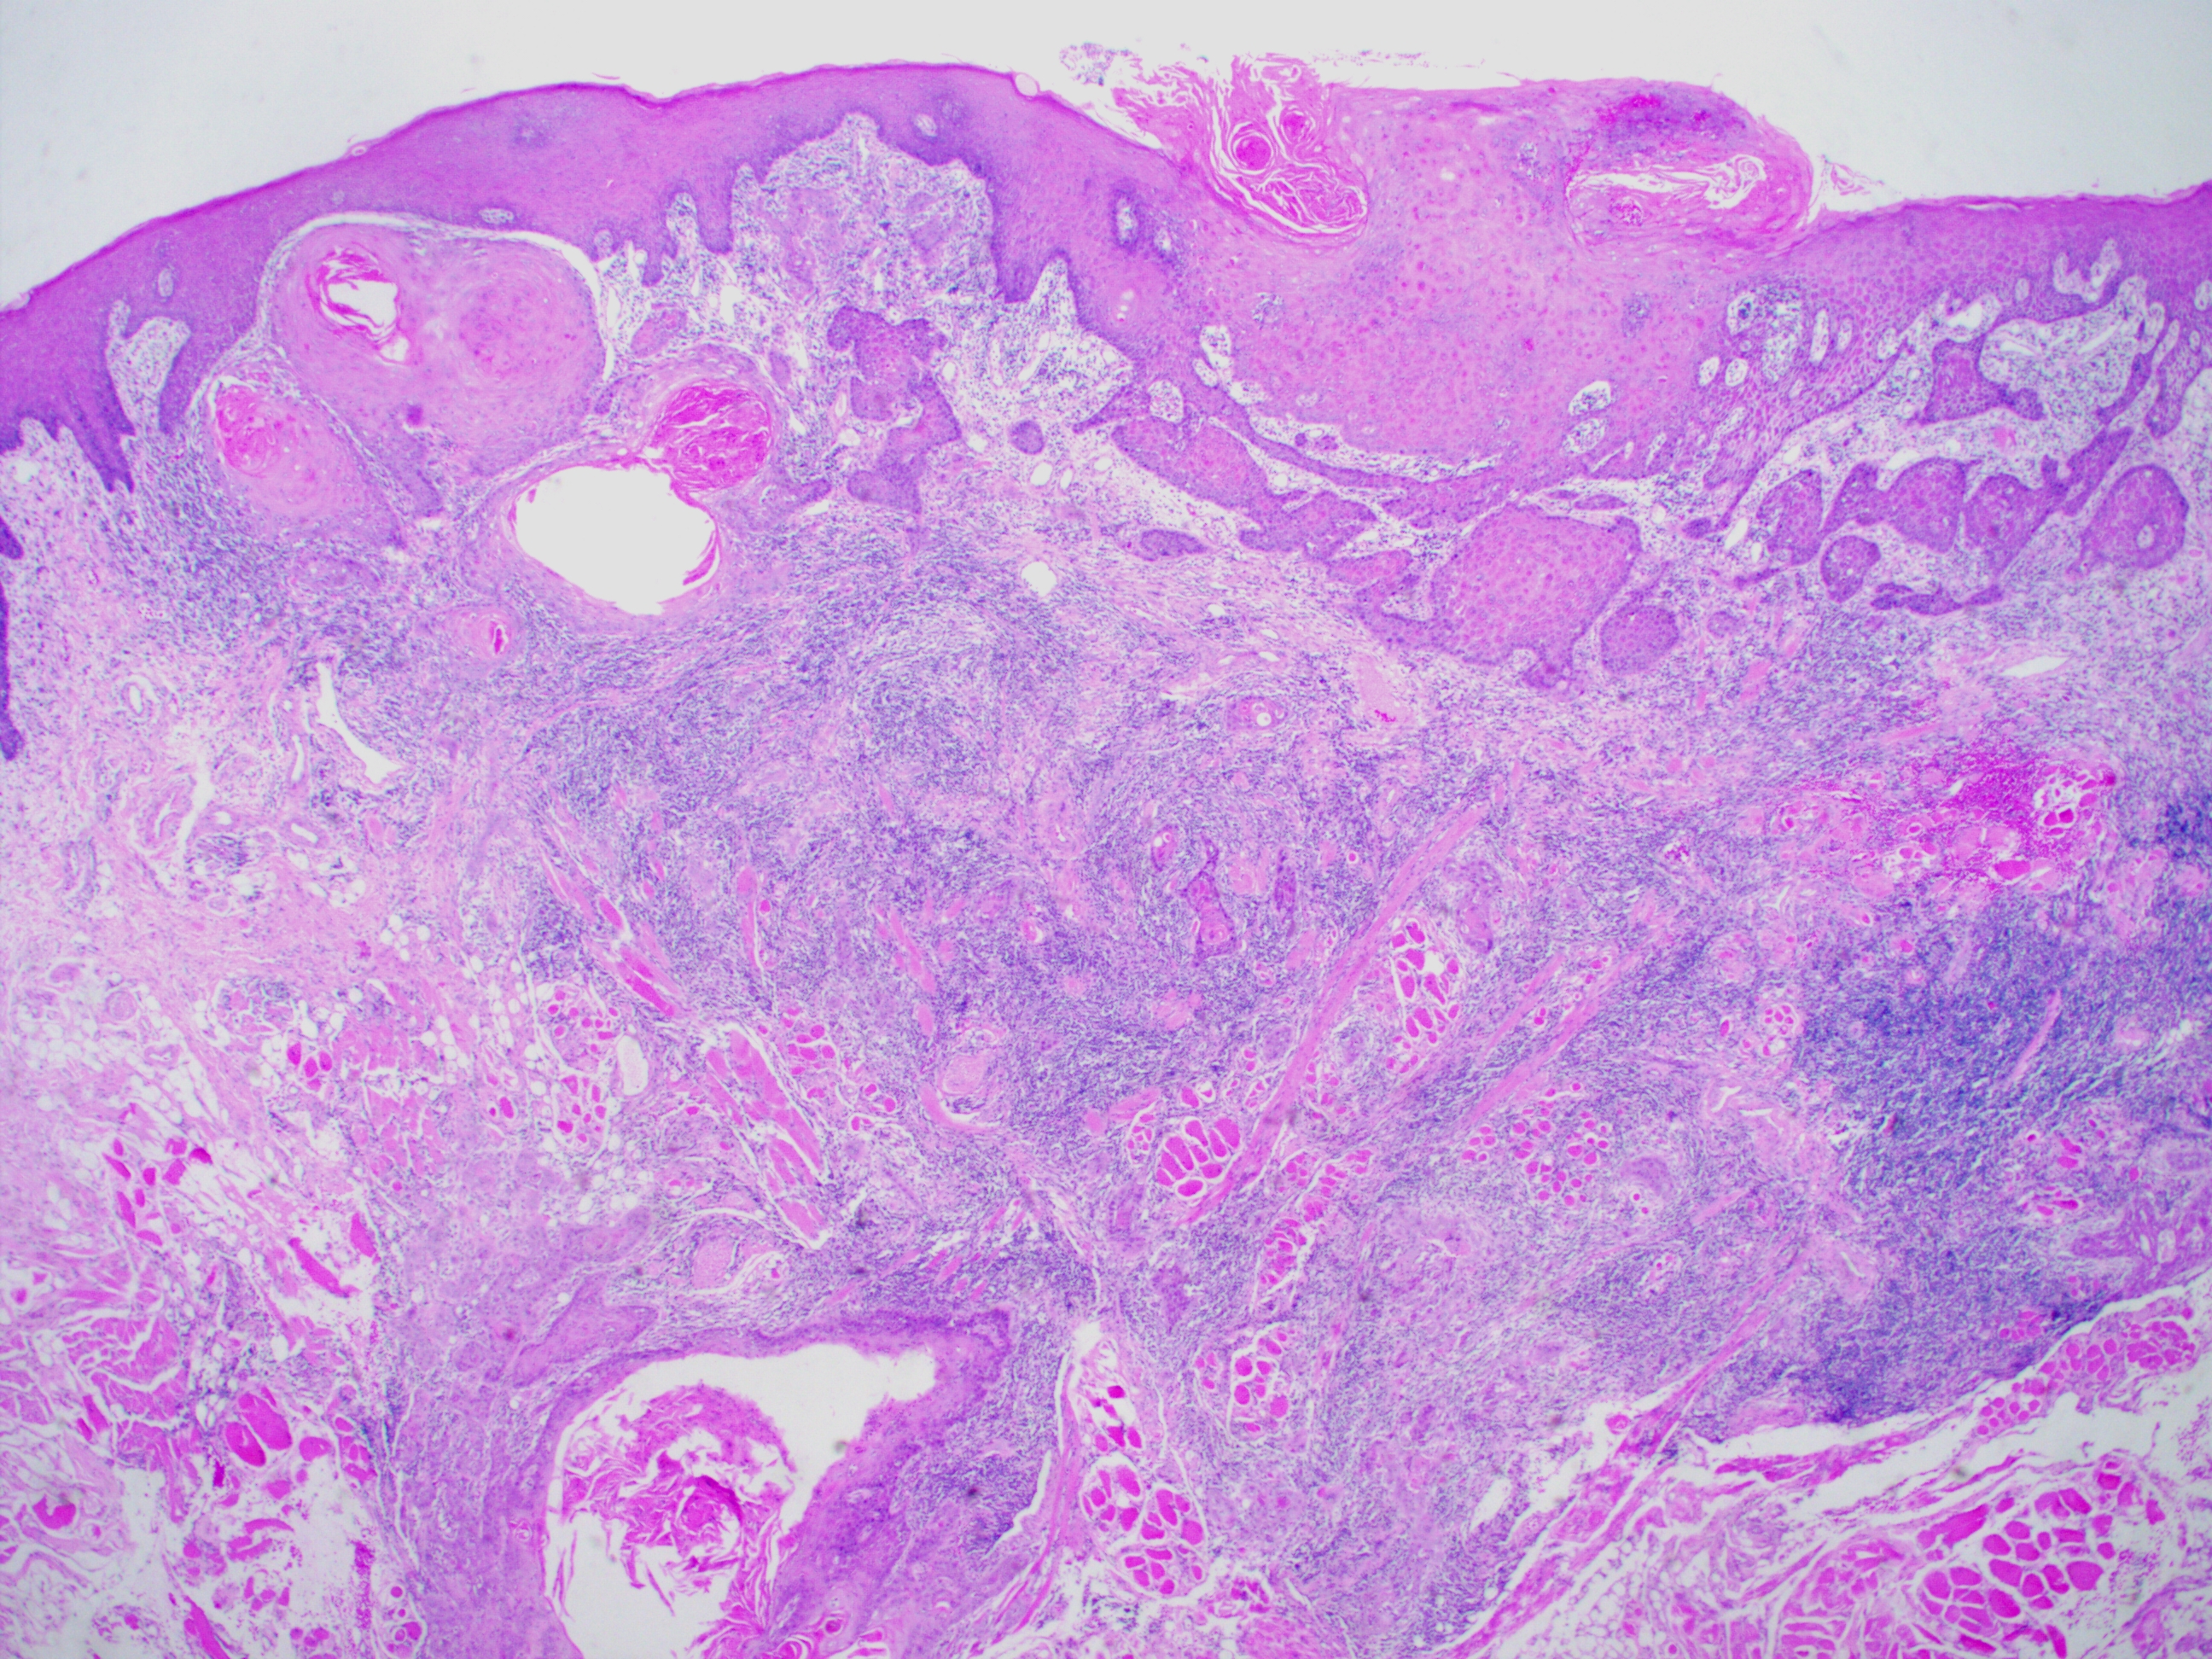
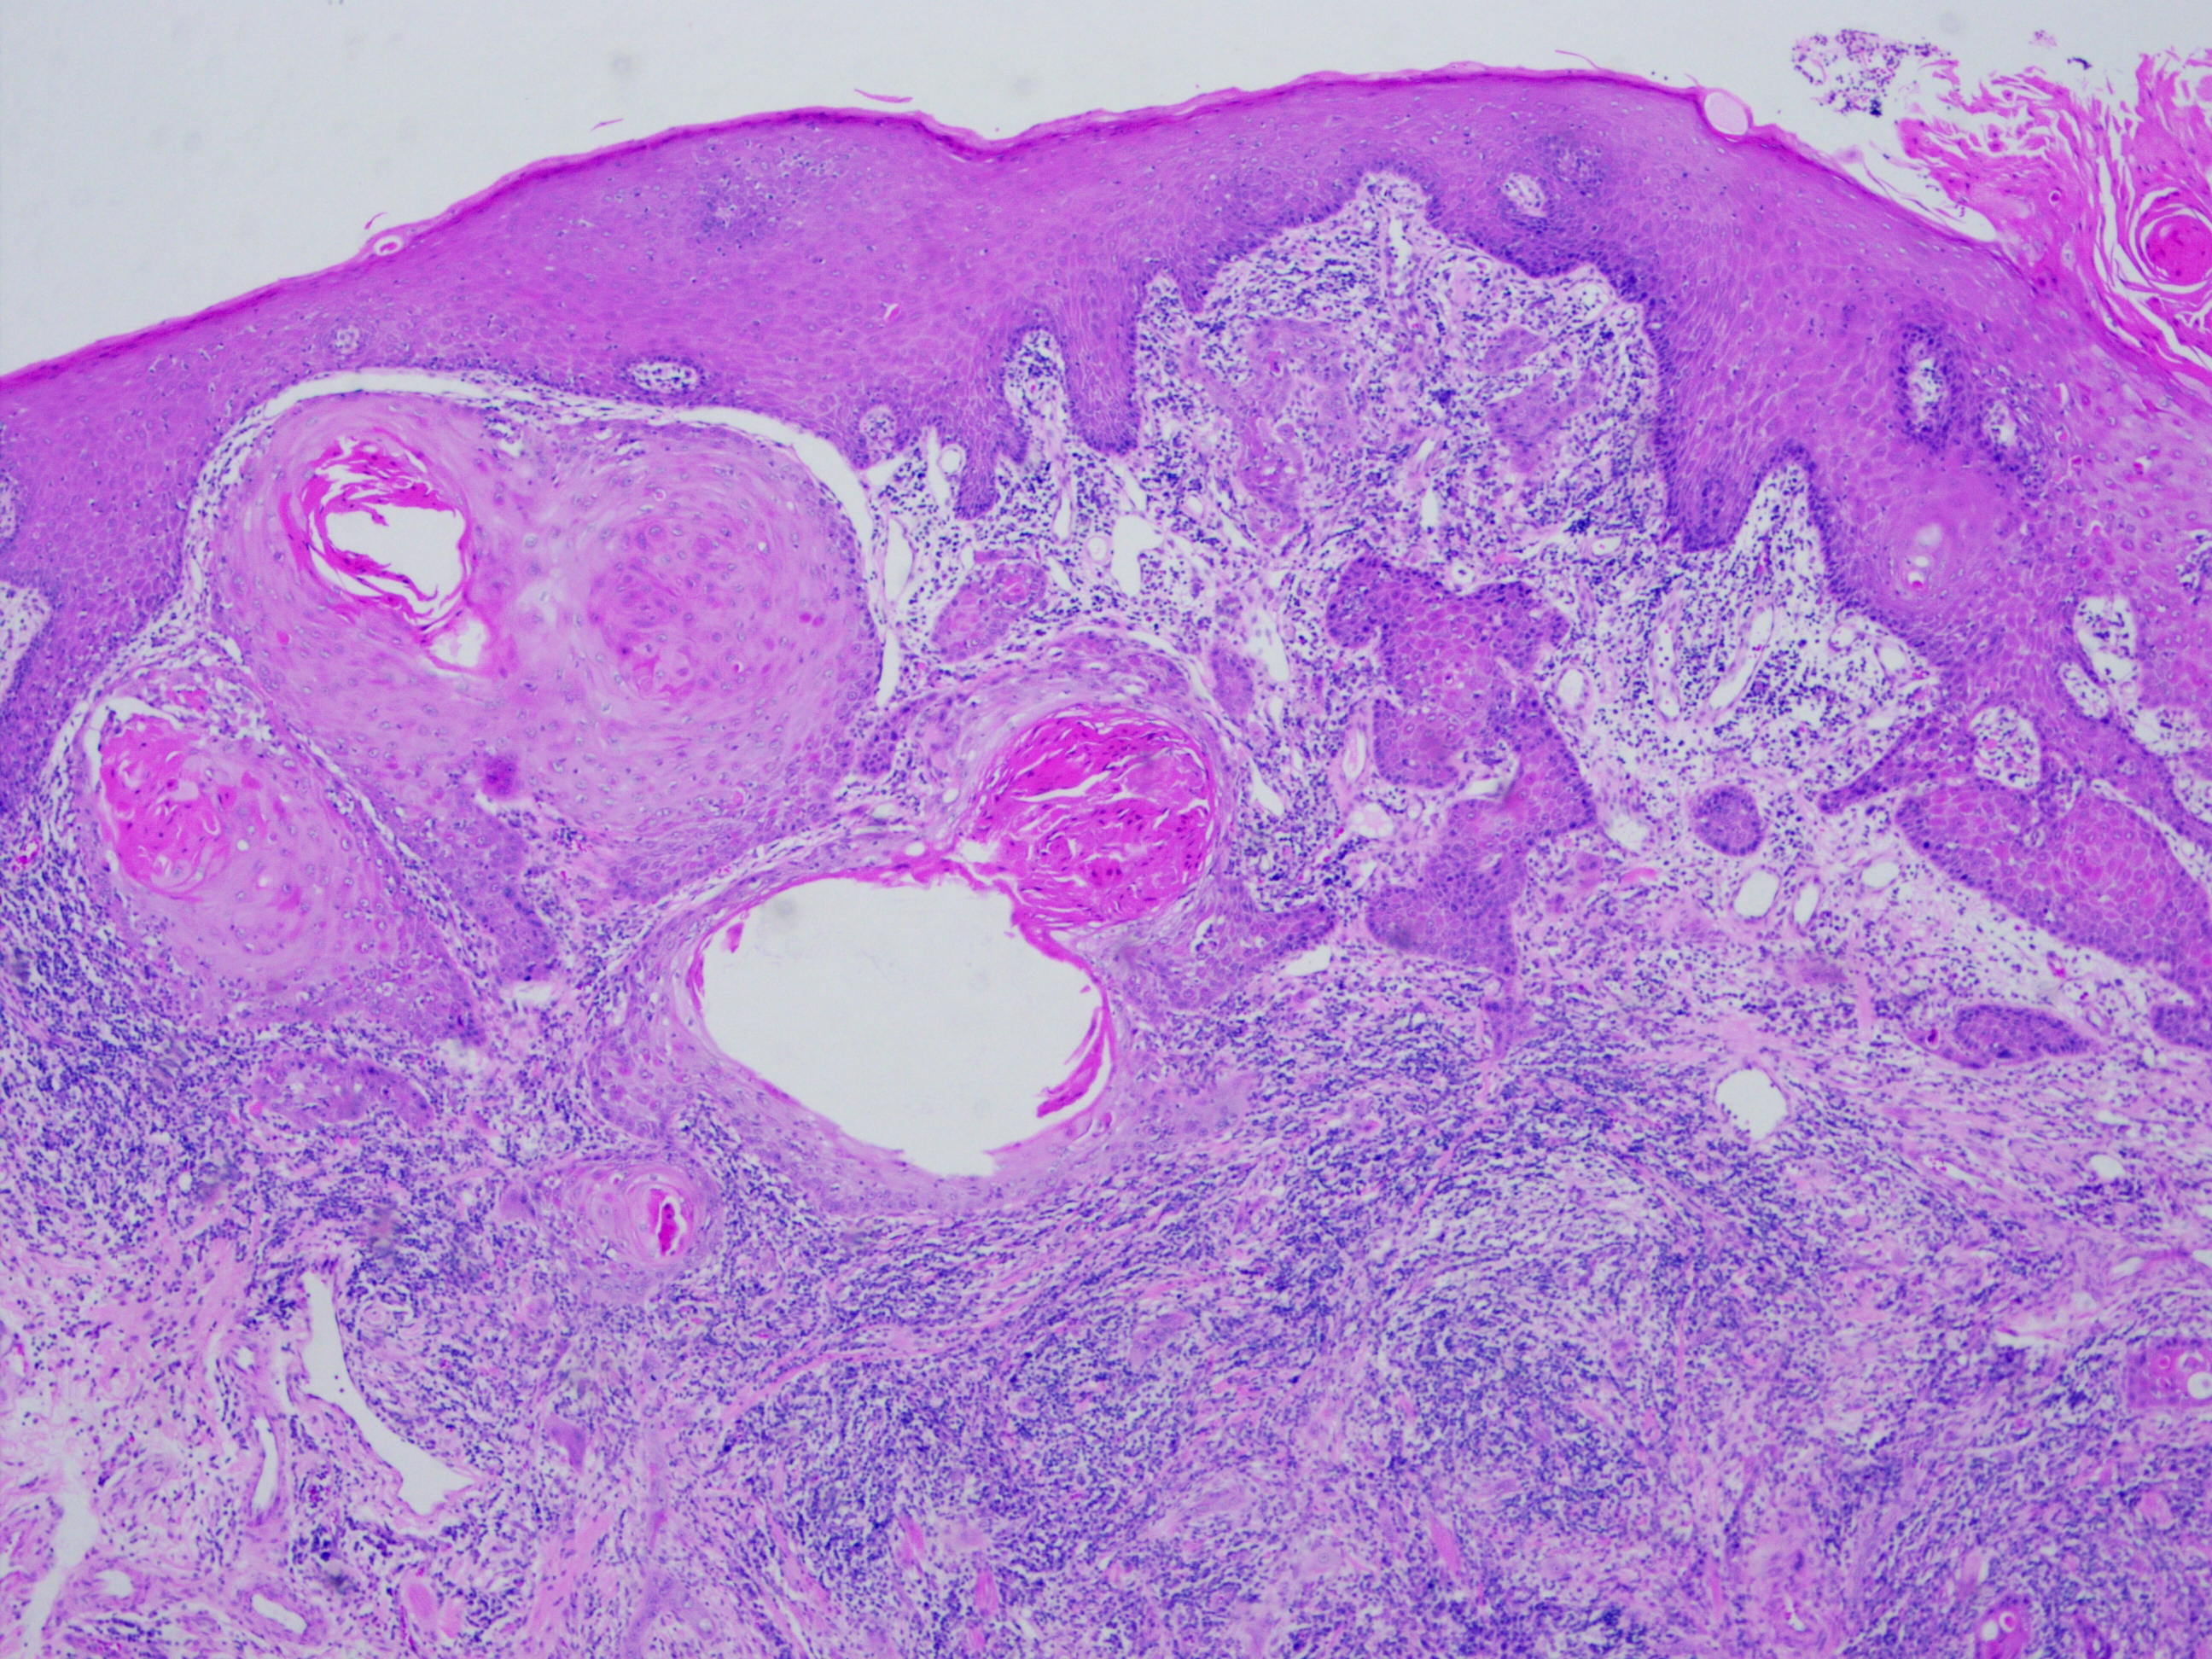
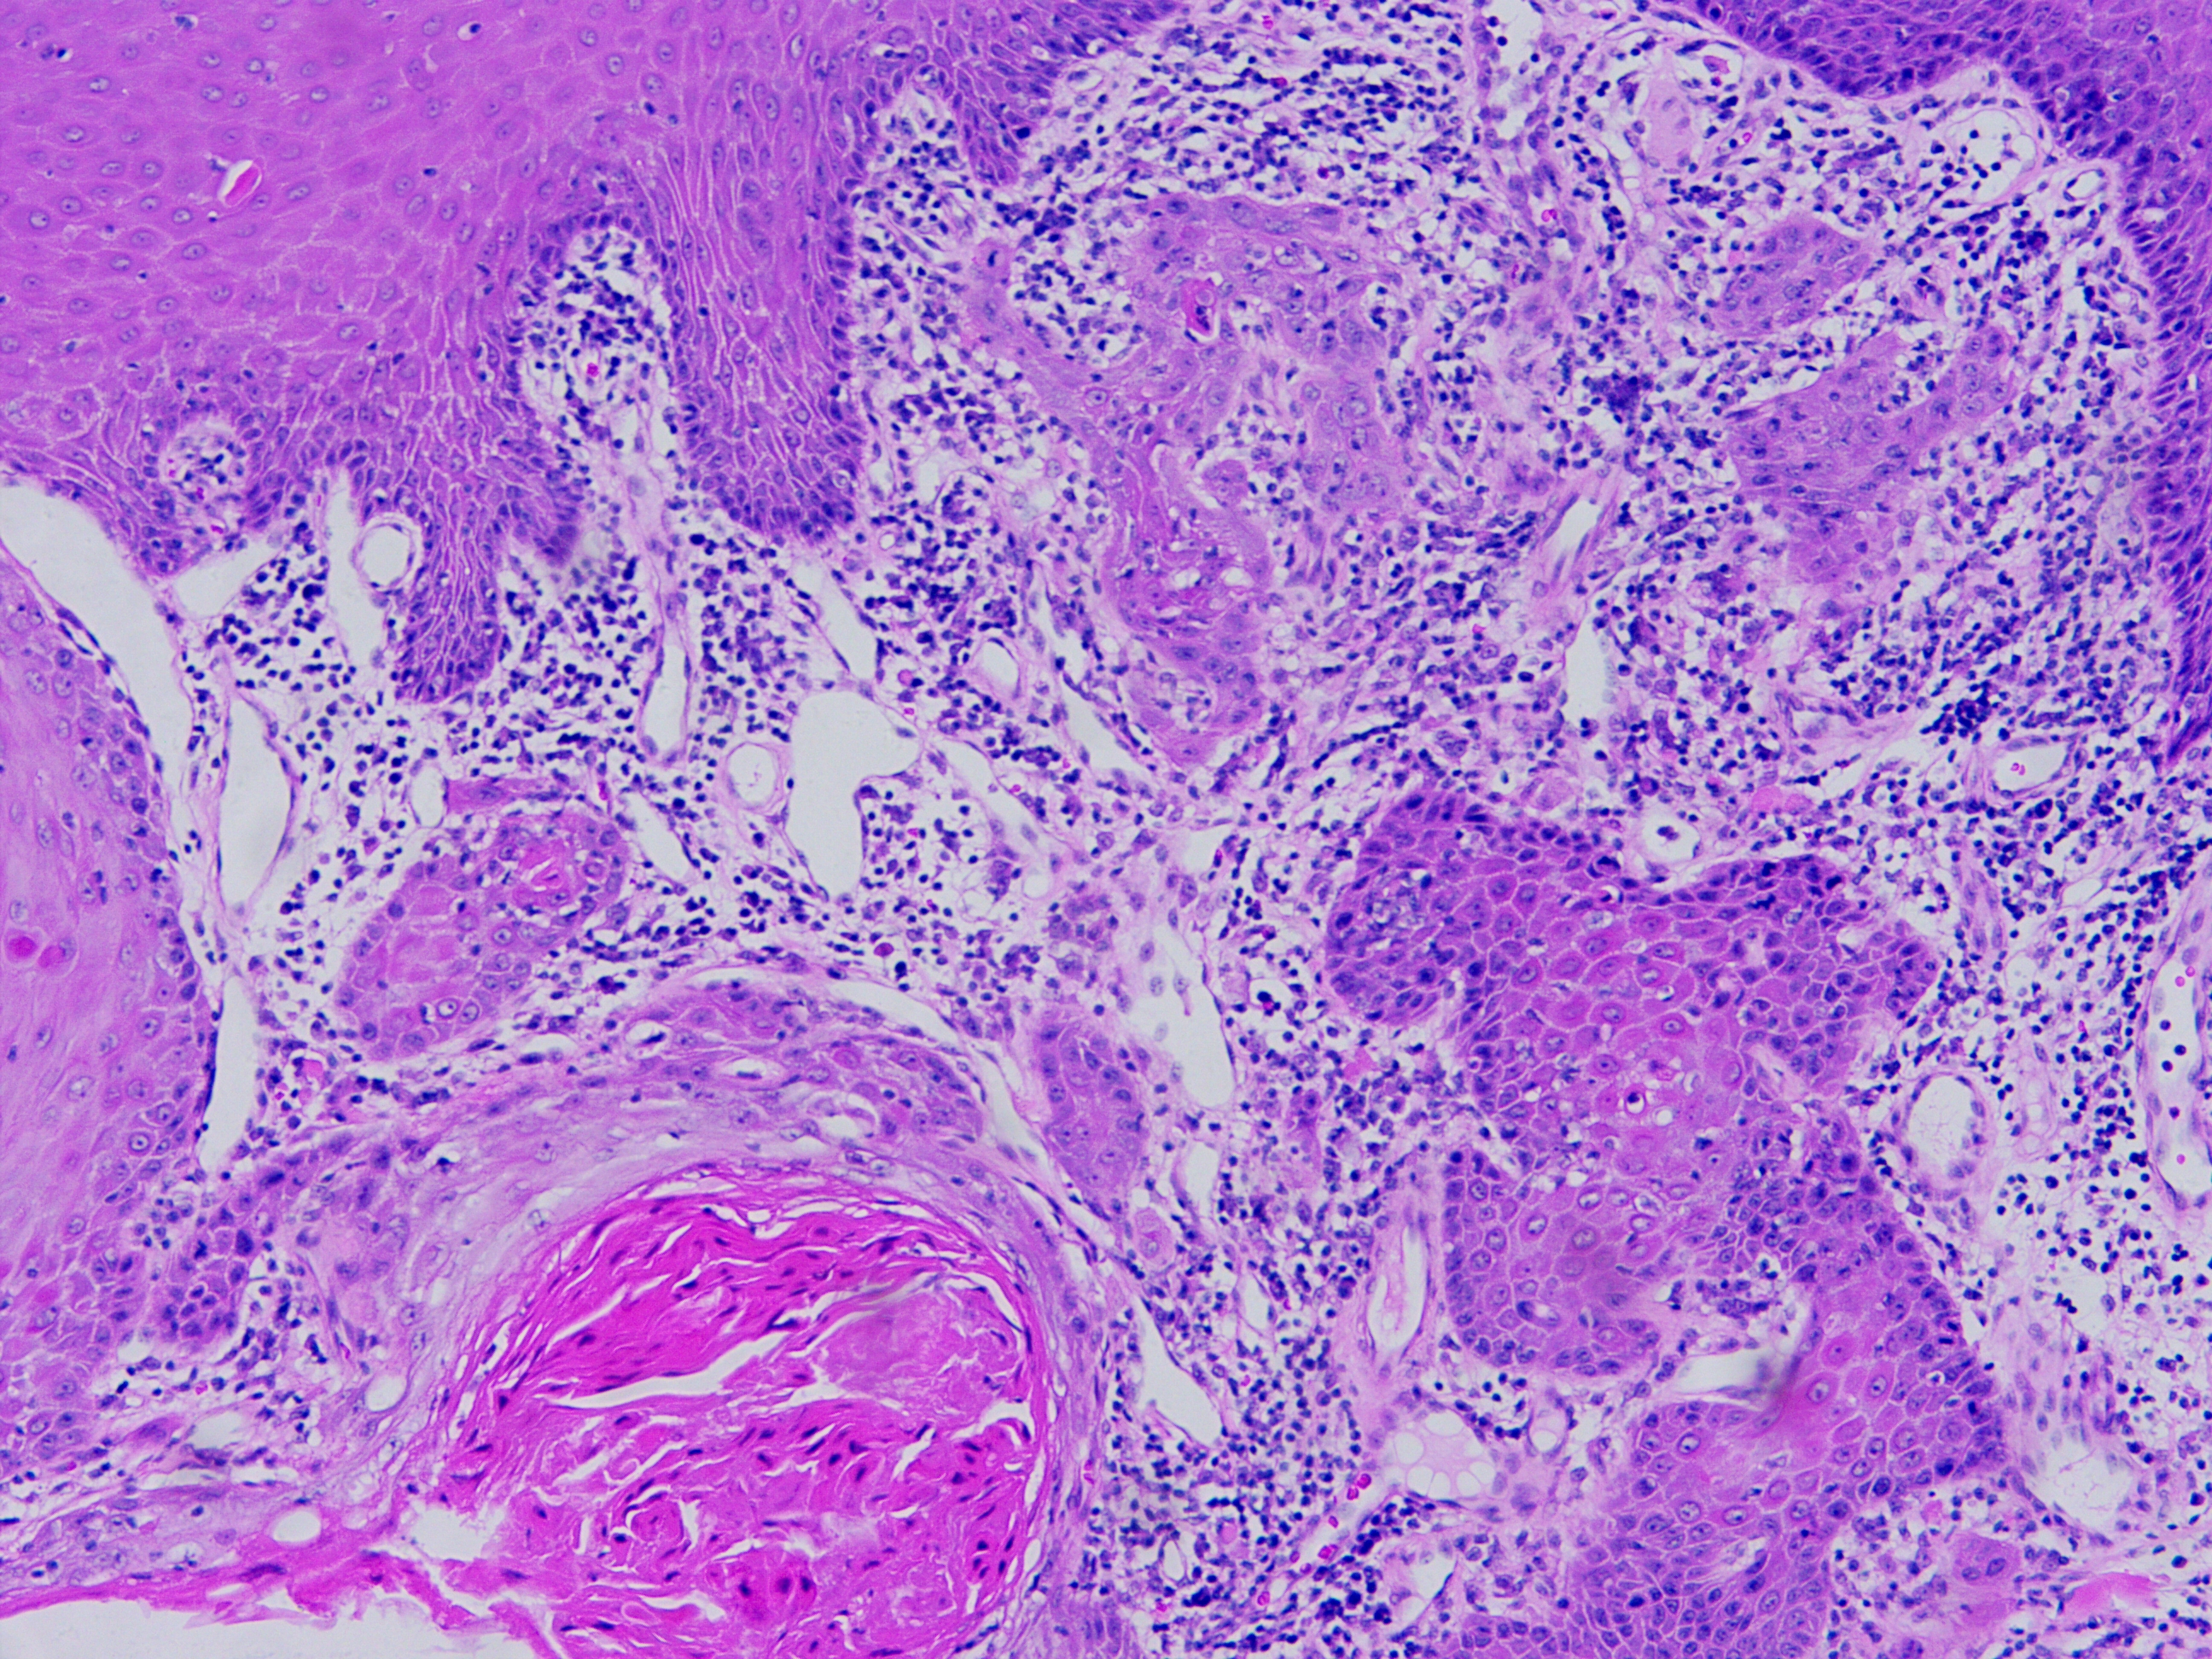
H&E-stained tissue from a patient who had surgery for a lesion of the tongue. The photos show the tumor at ×20, ×40 and ×100, in that order.
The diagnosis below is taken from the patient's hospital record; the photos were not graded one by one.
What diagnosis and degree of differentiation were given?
Squamous cell carcinoma, well differentiated.